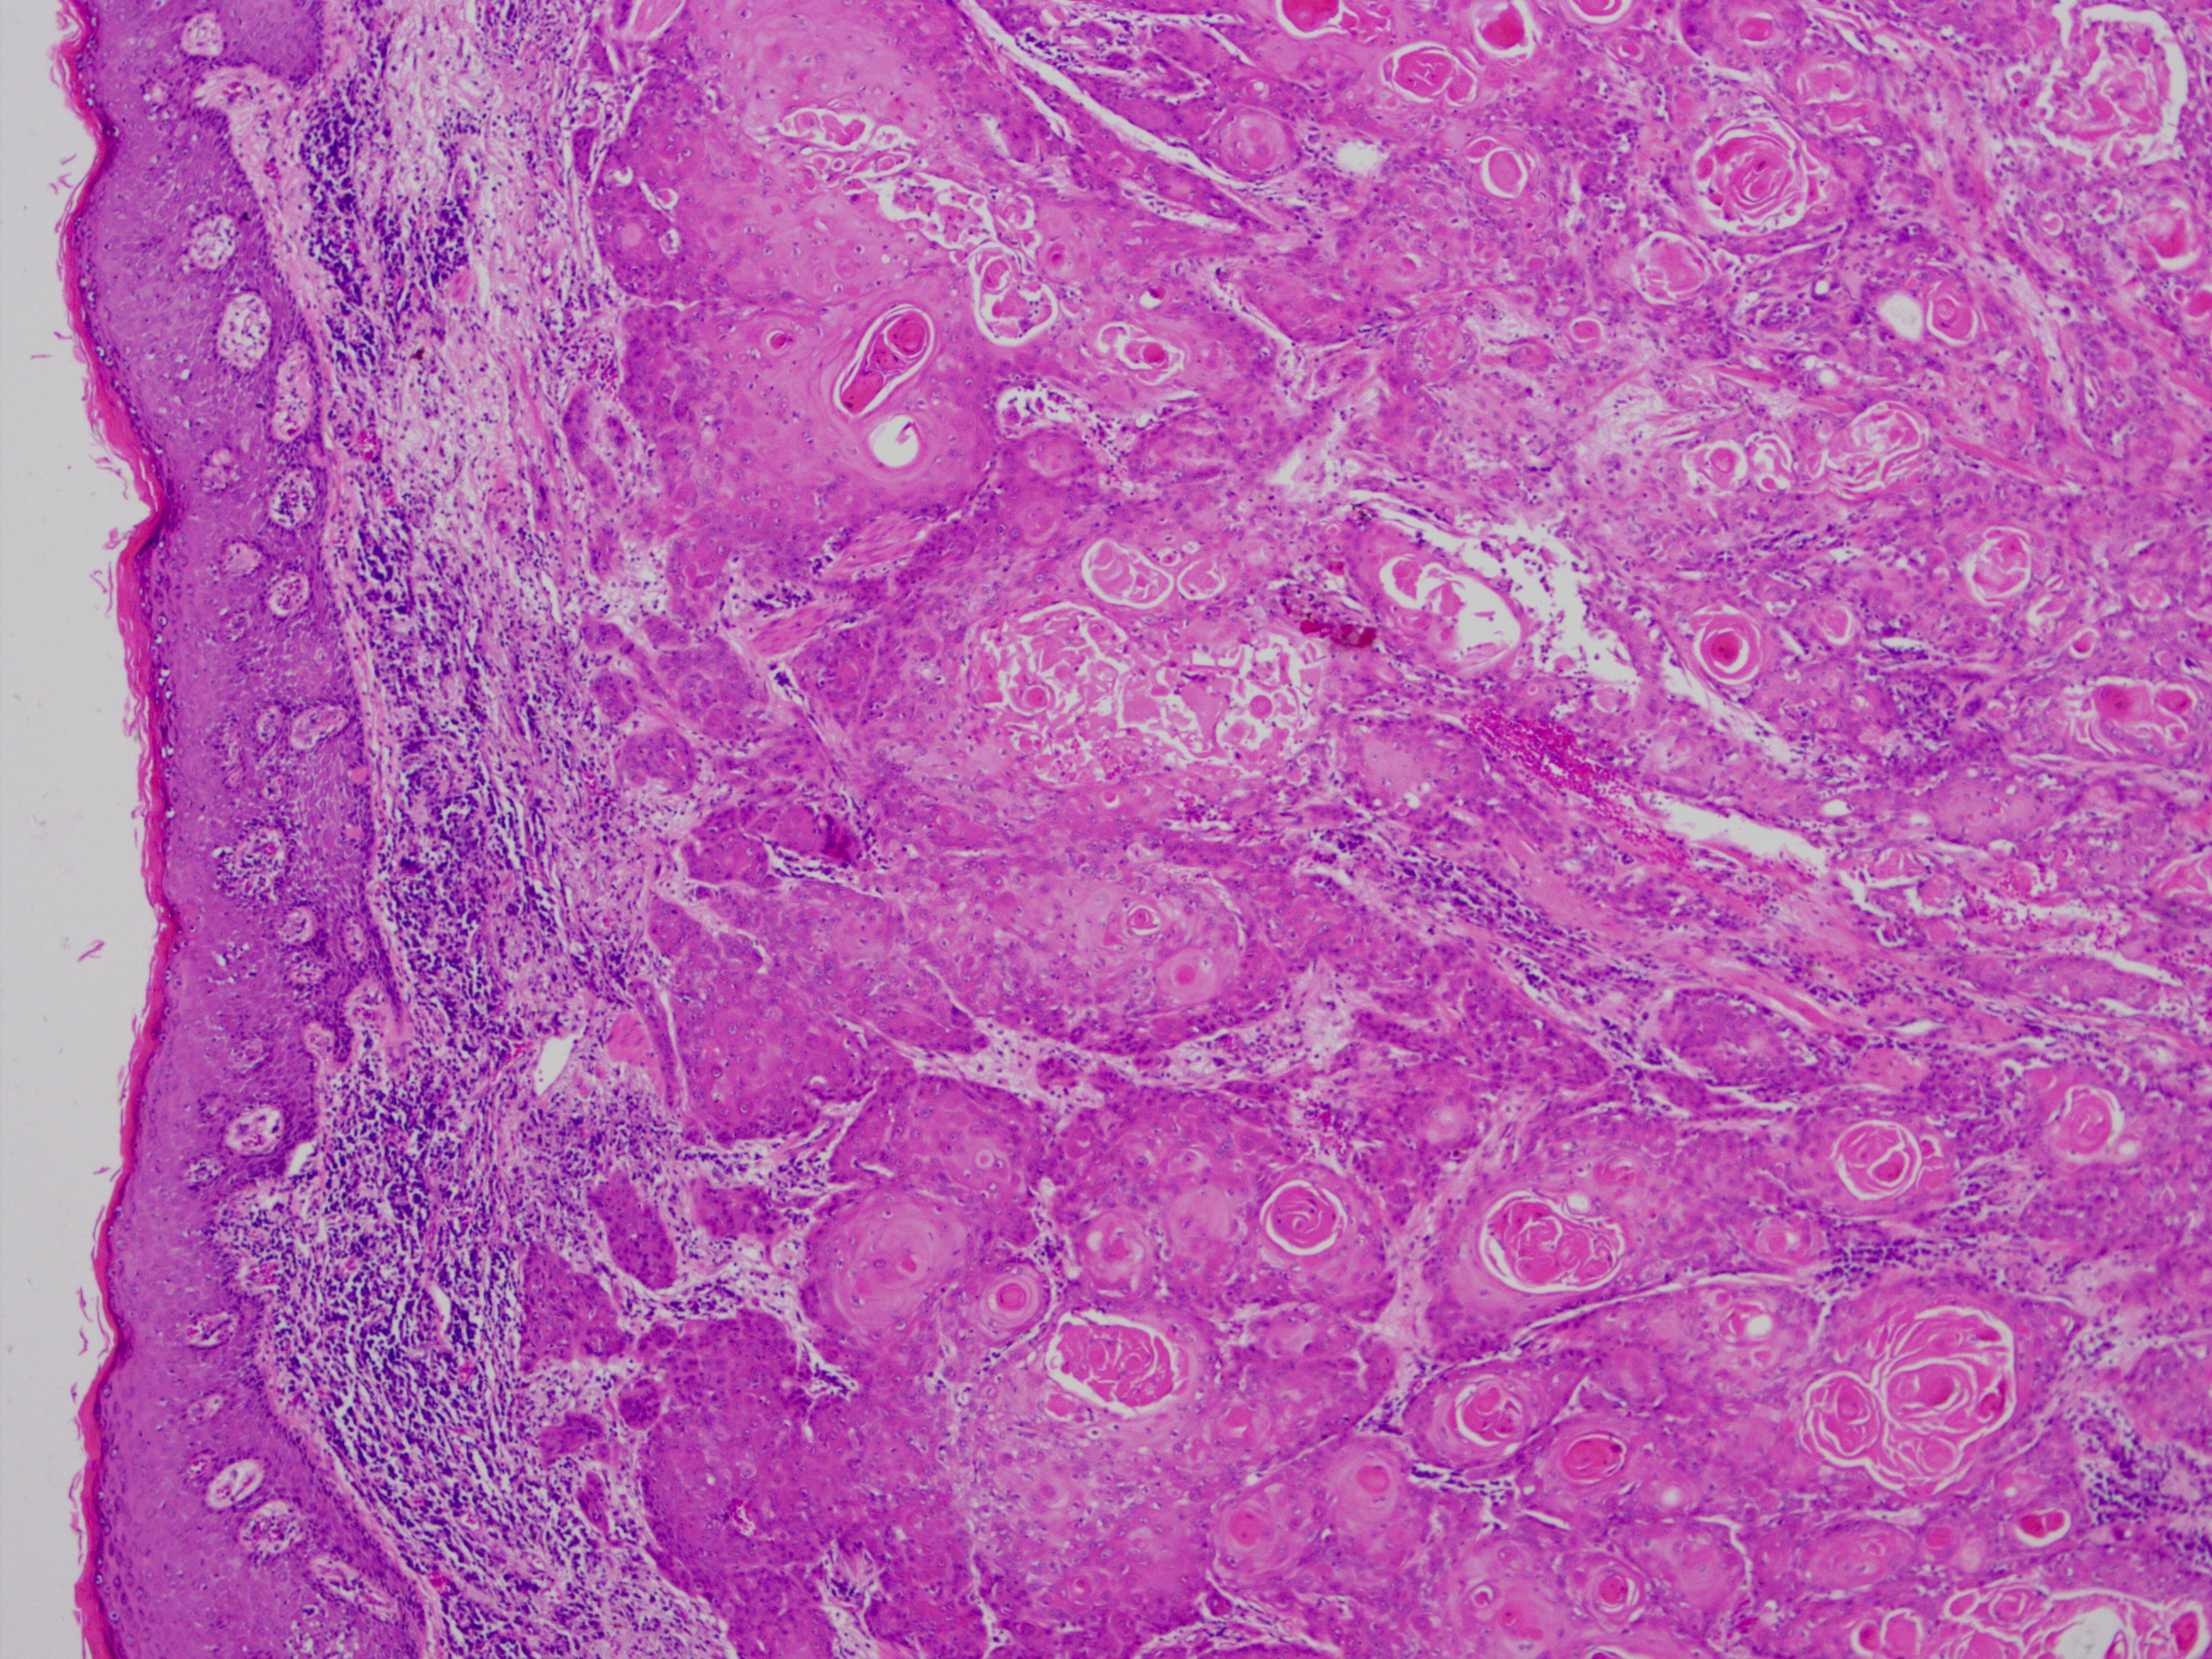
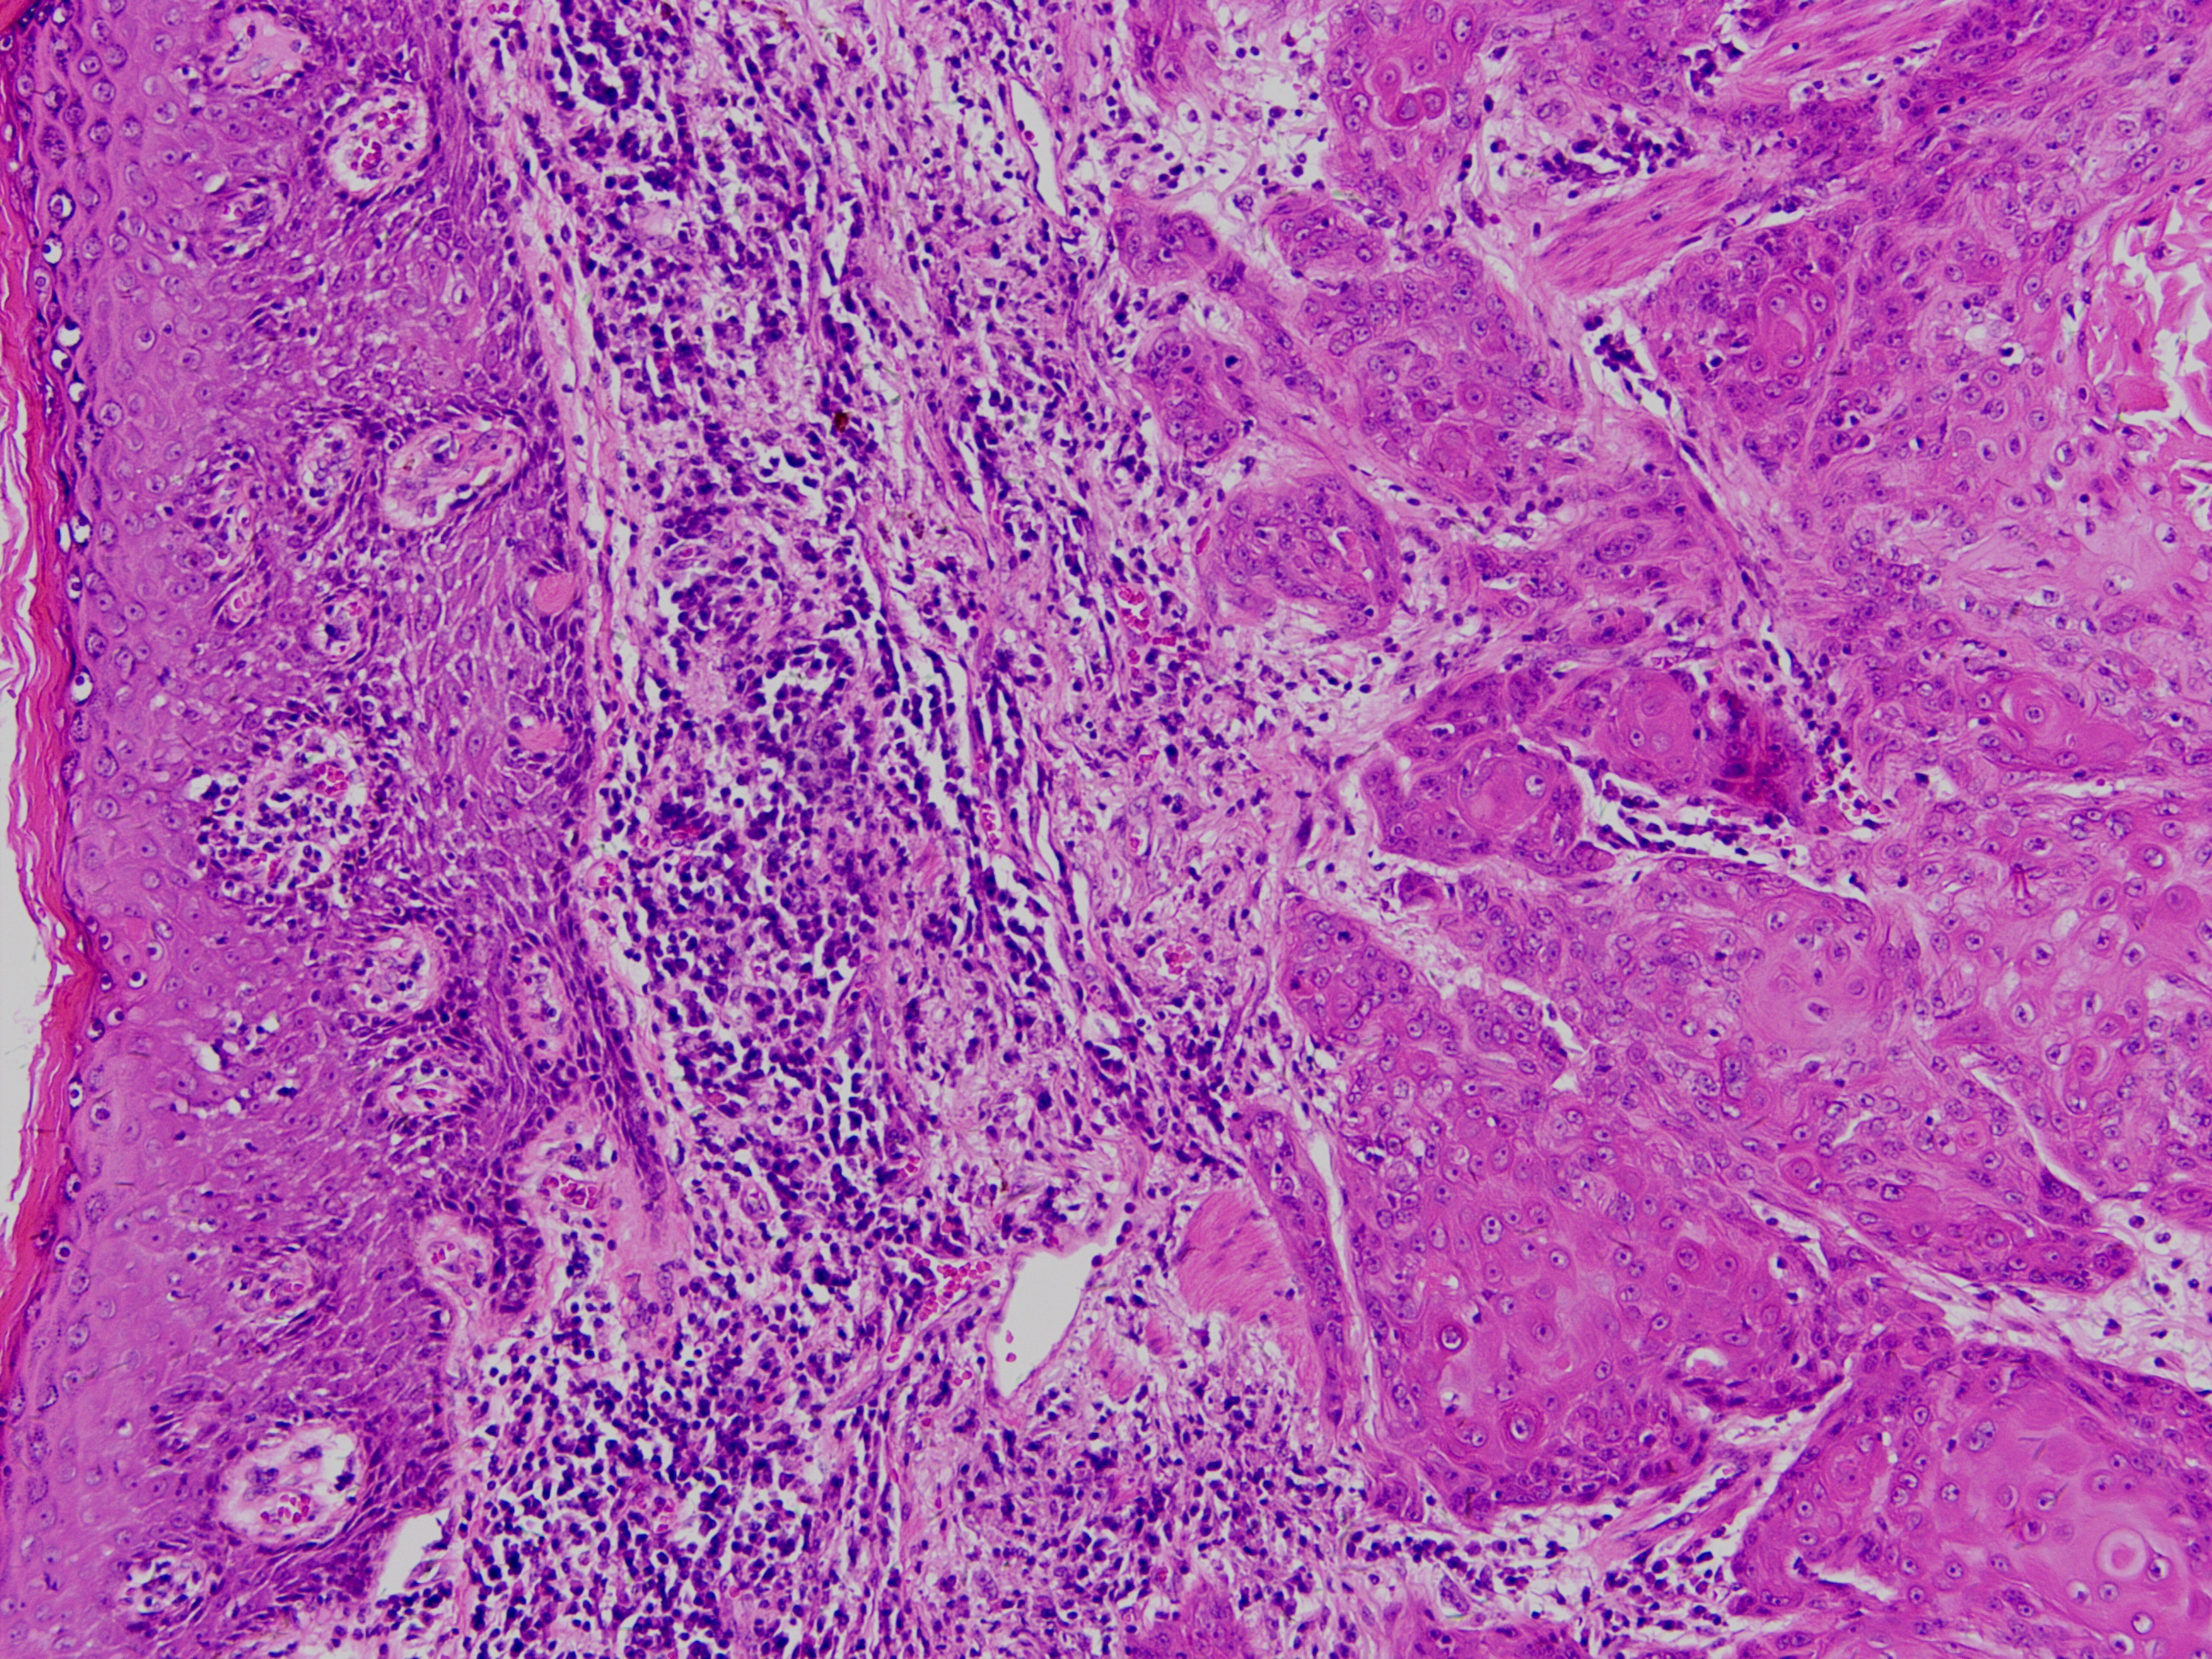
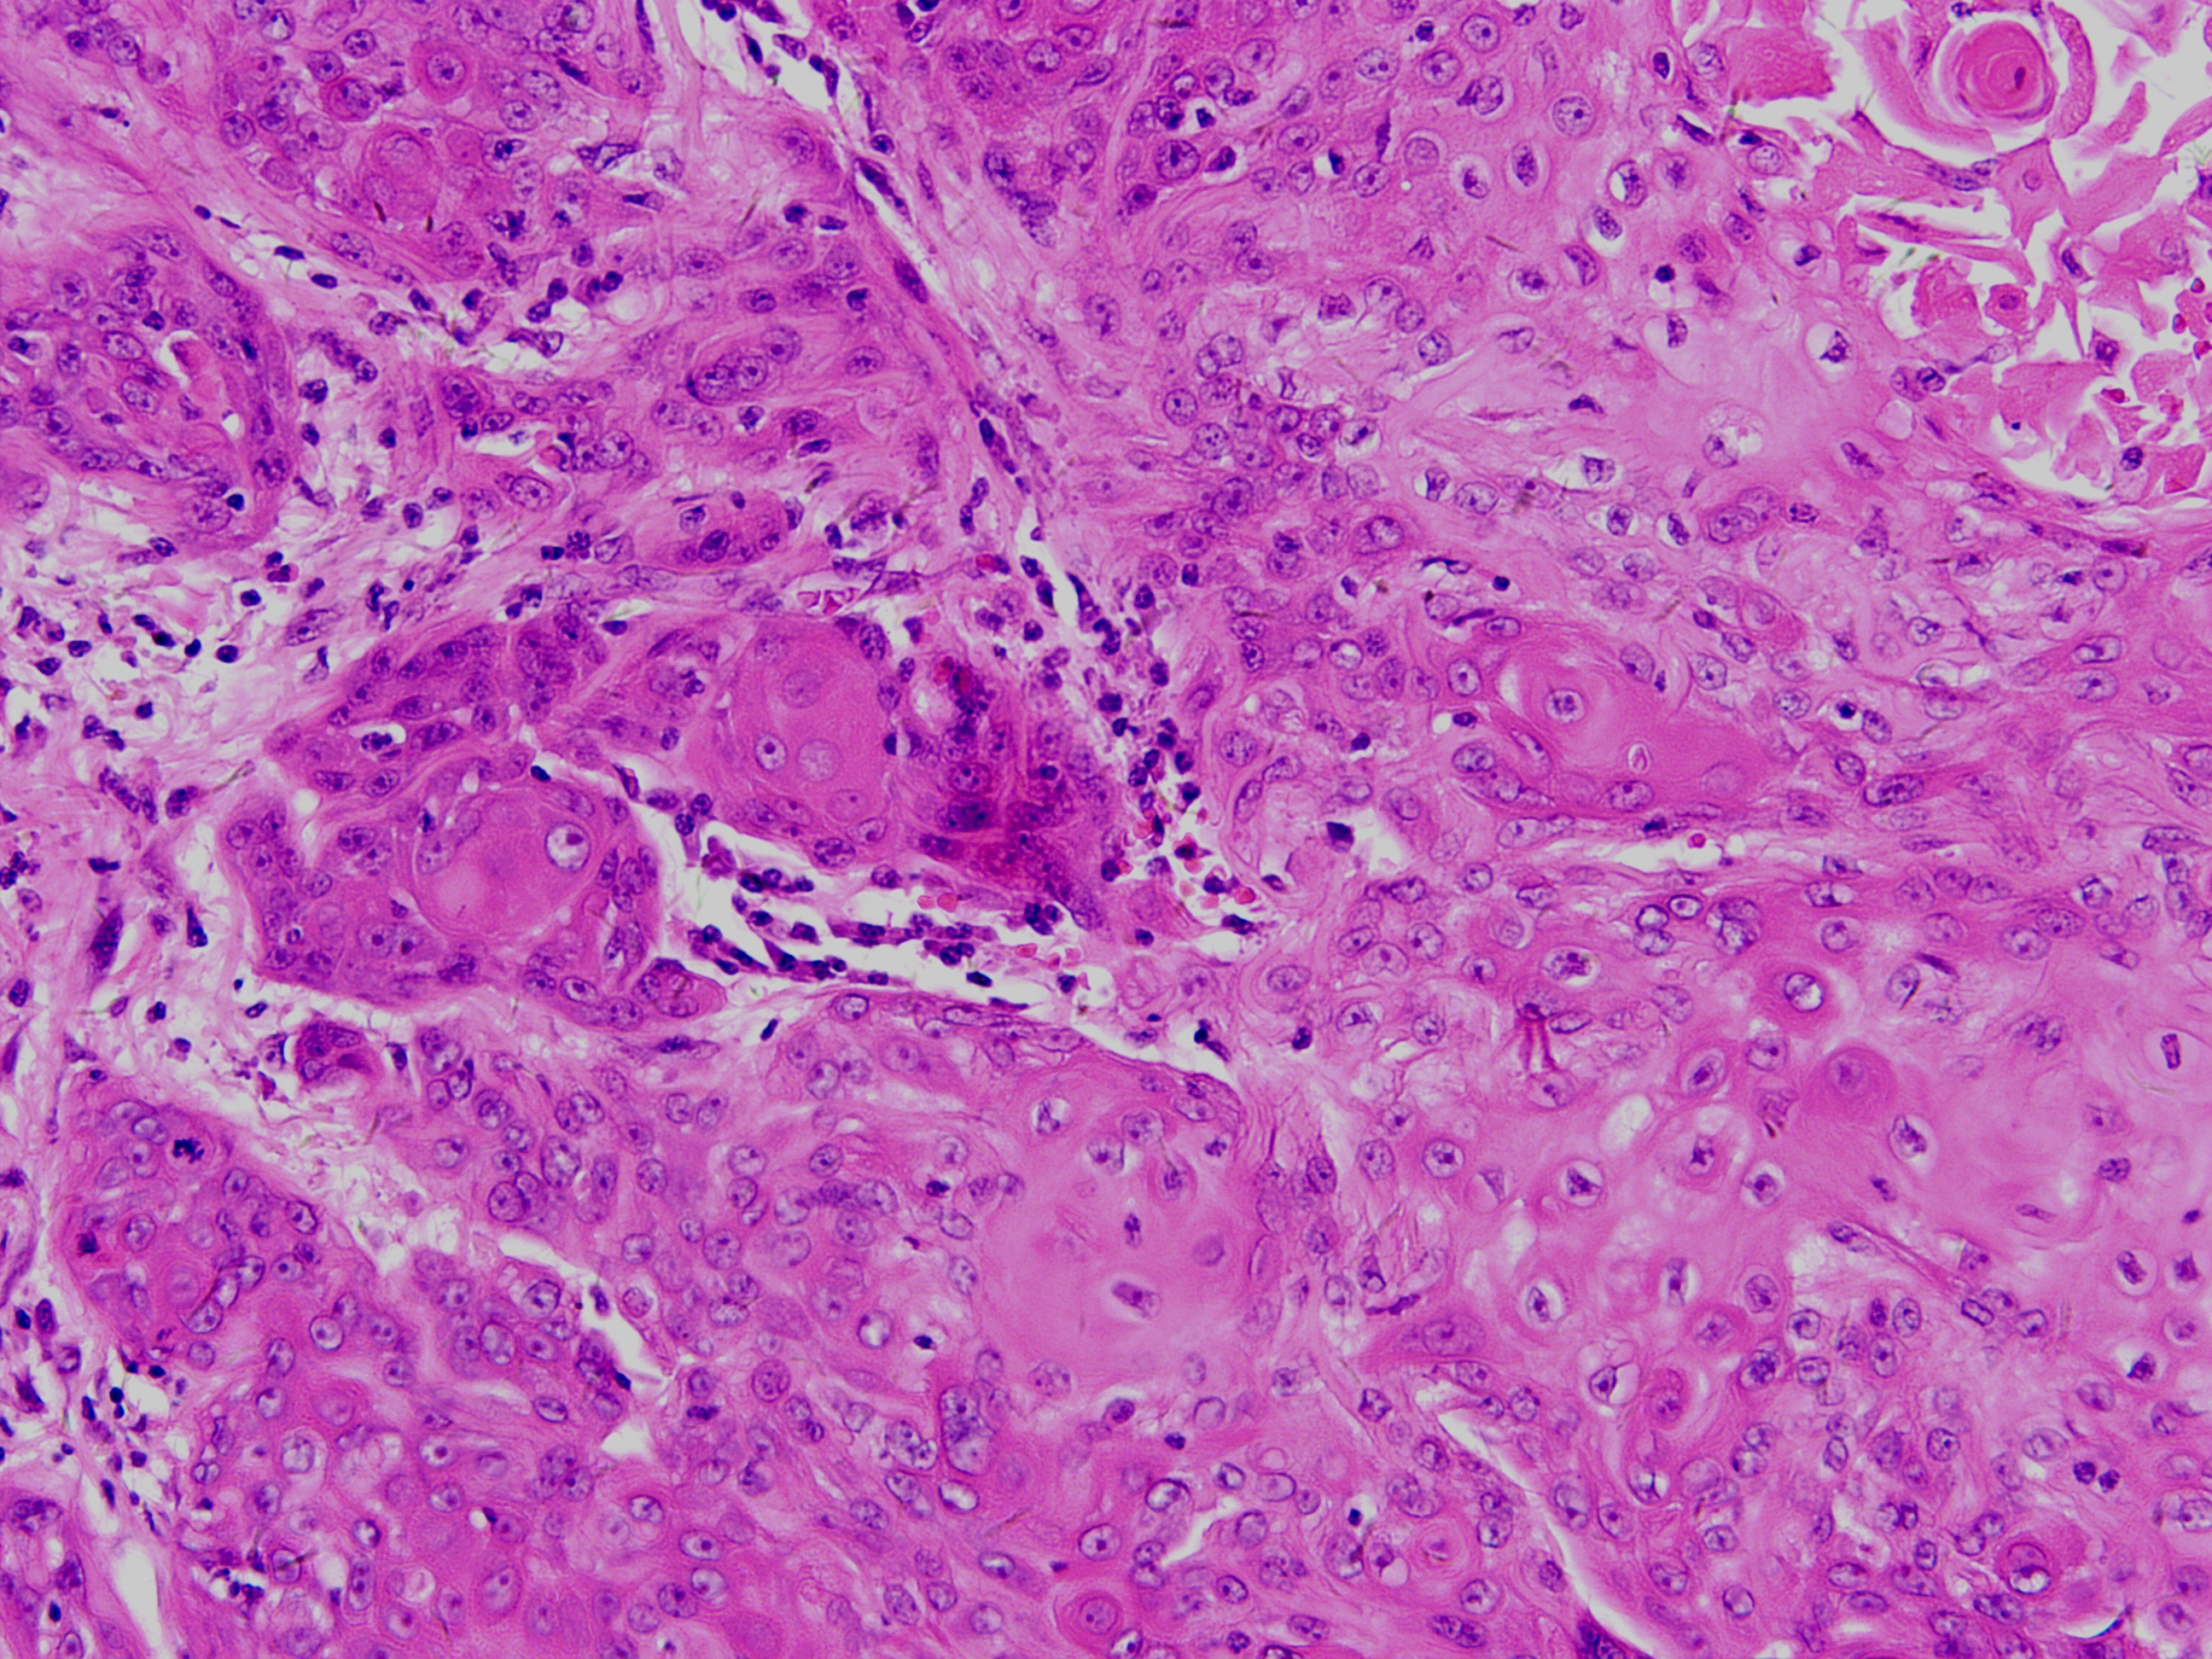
Light microscopy, hematoxylin and eosin stain, tissue from the gingiva or jaw. In view is the tumor with objectives of 4×, 10× and 20×, in that order.
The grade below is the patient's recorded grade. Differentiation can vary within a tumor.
The tumor was diagnosed as moderately differentiated squamous cell carcinoma of the gingiva or jaw.